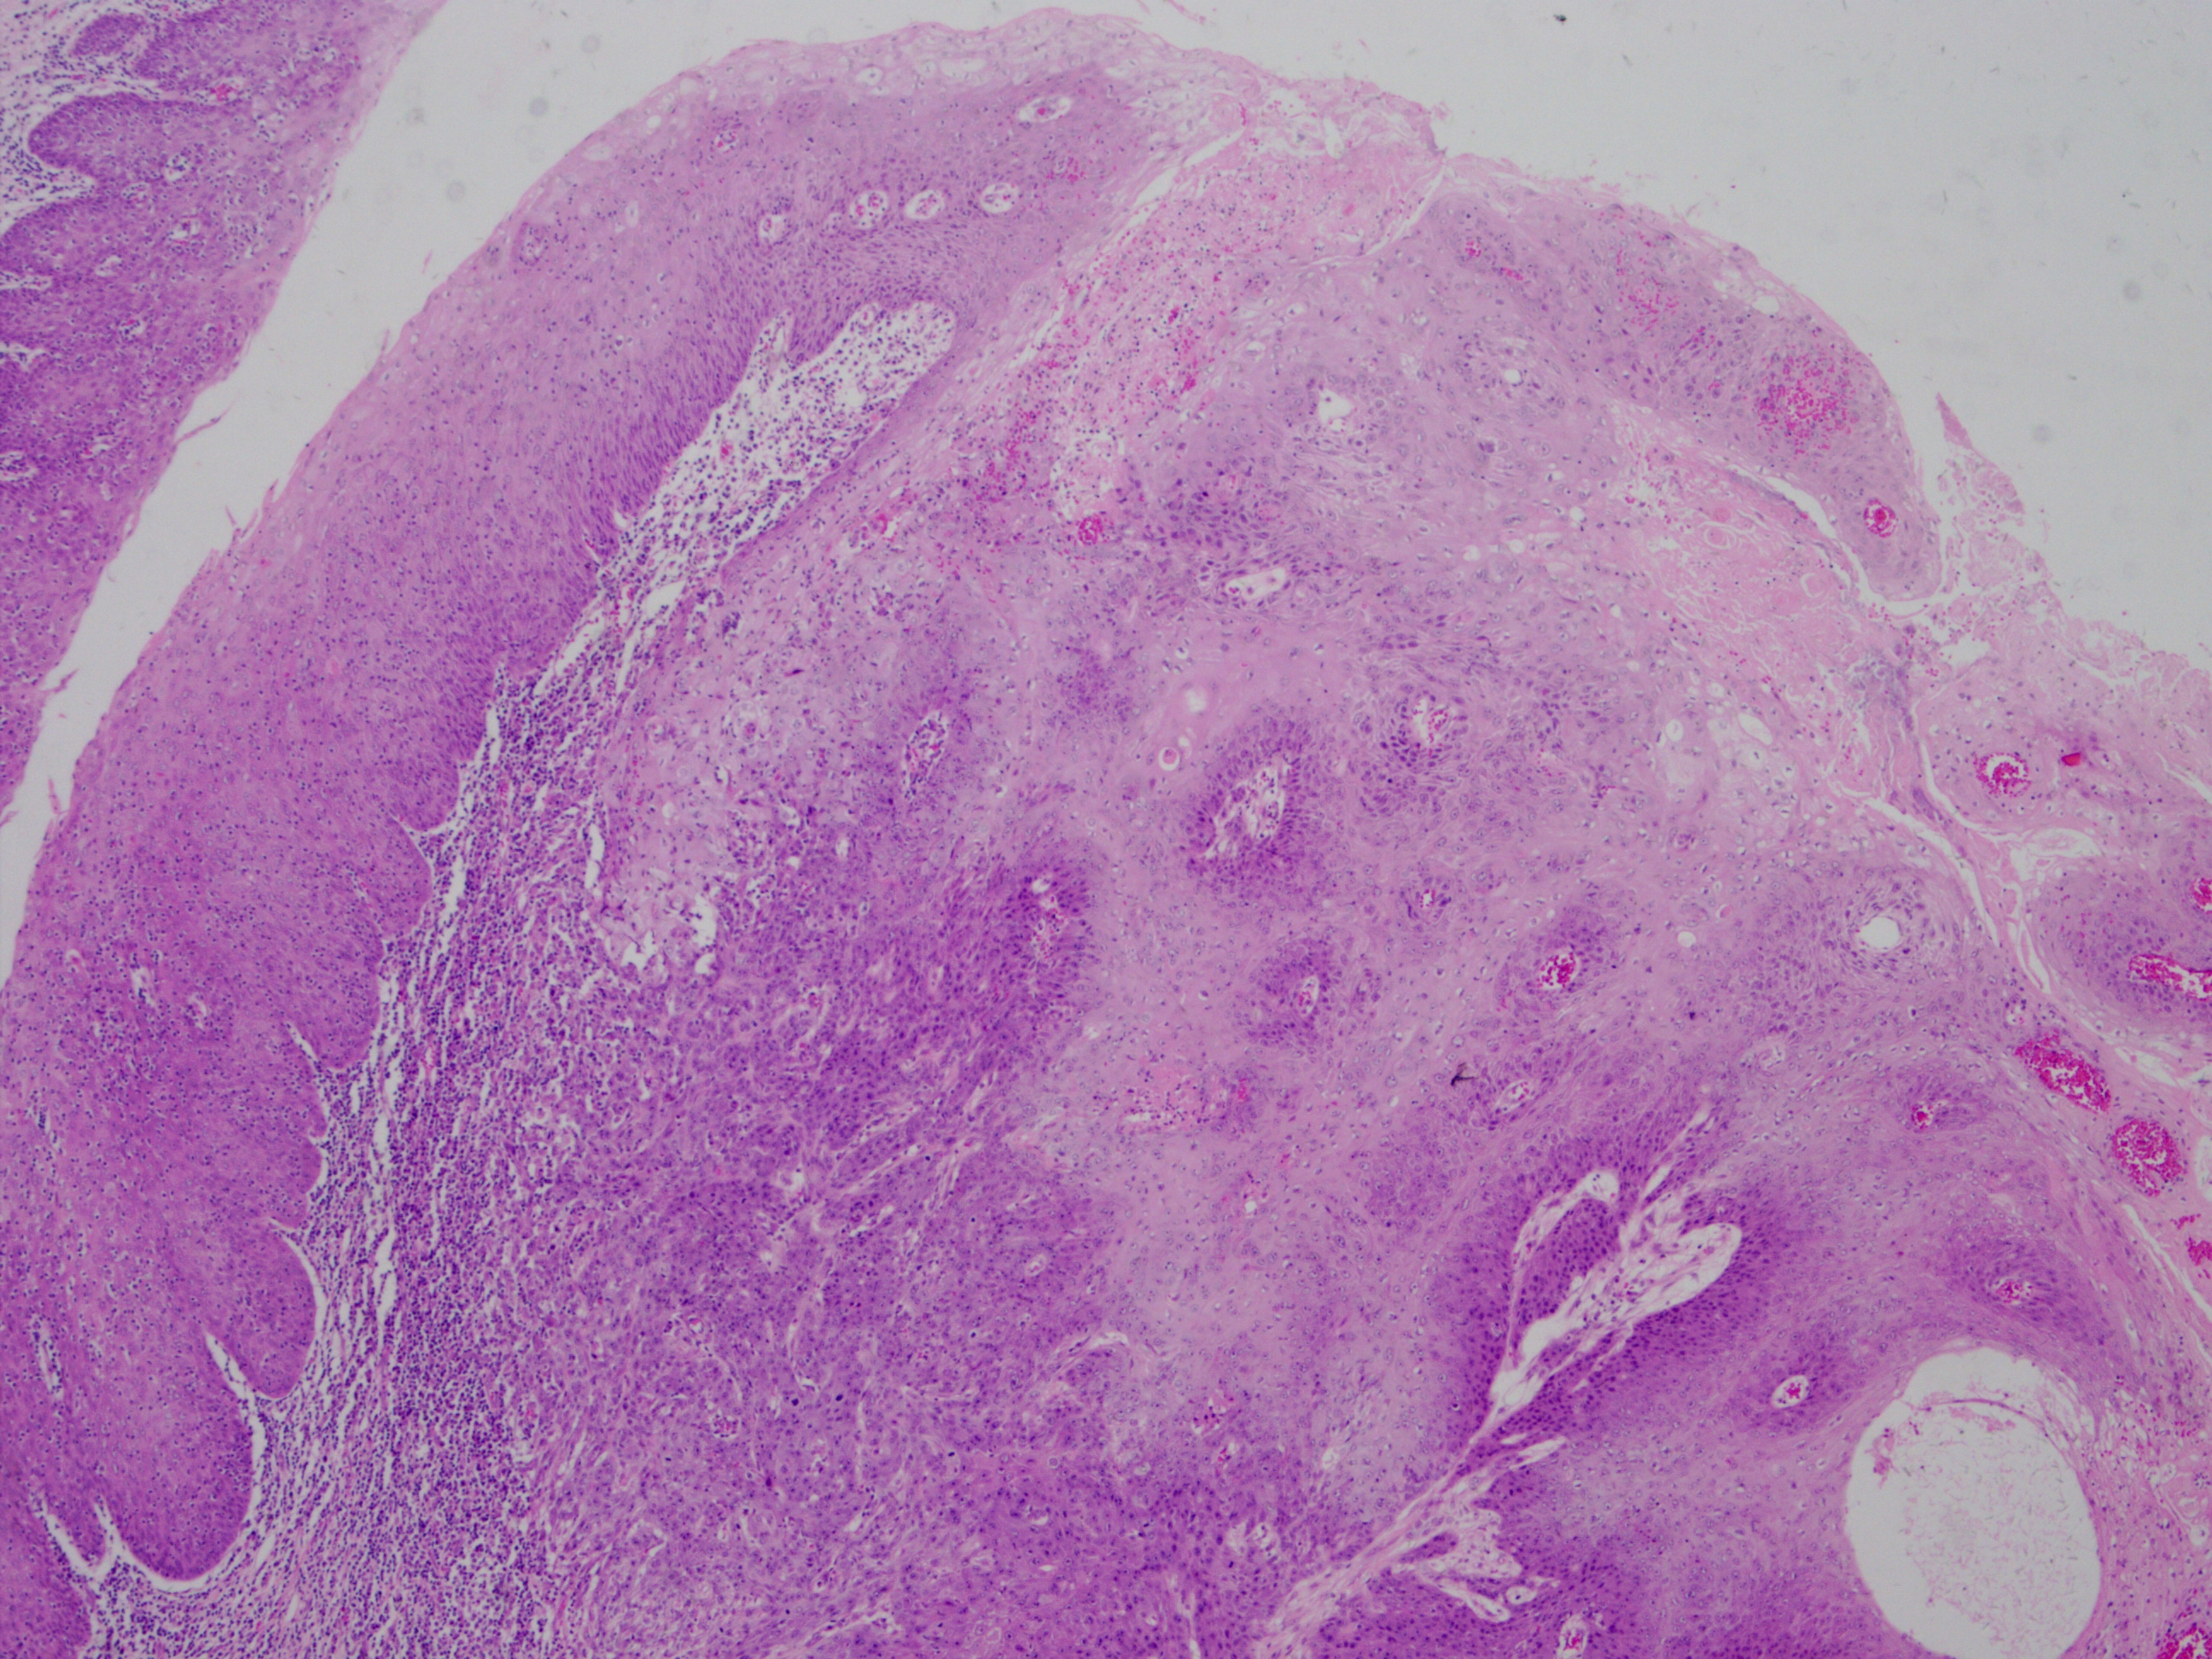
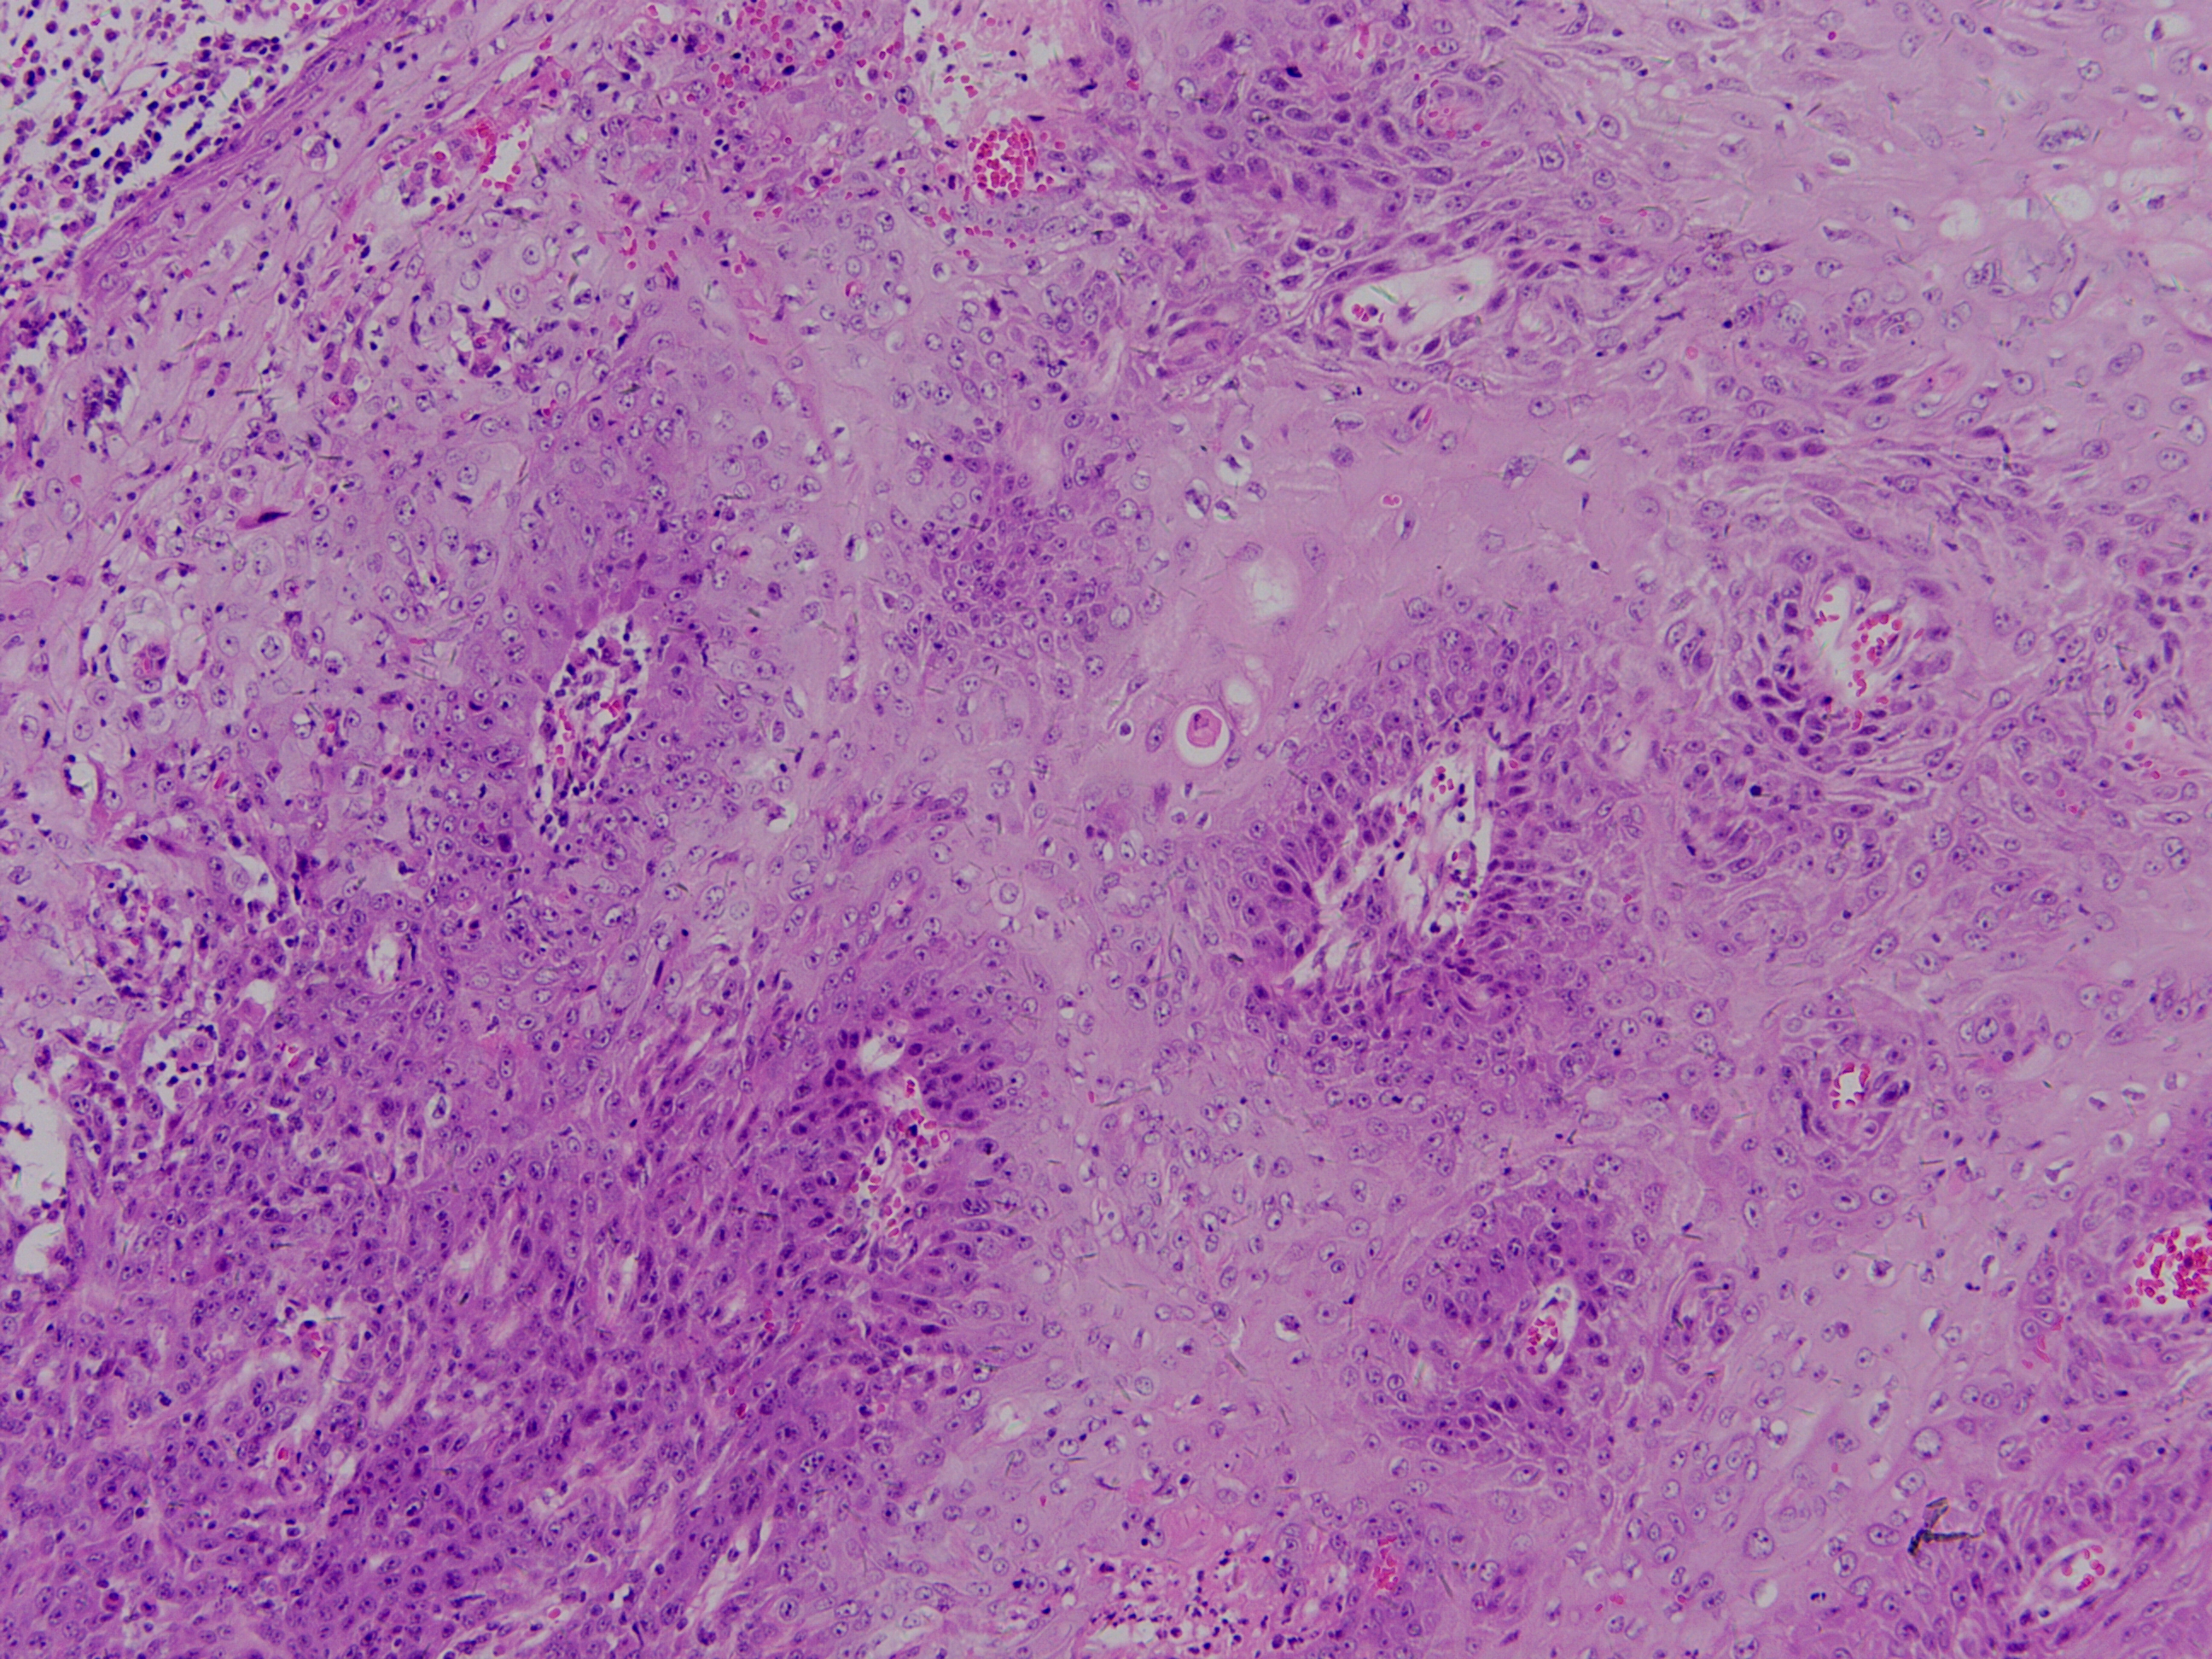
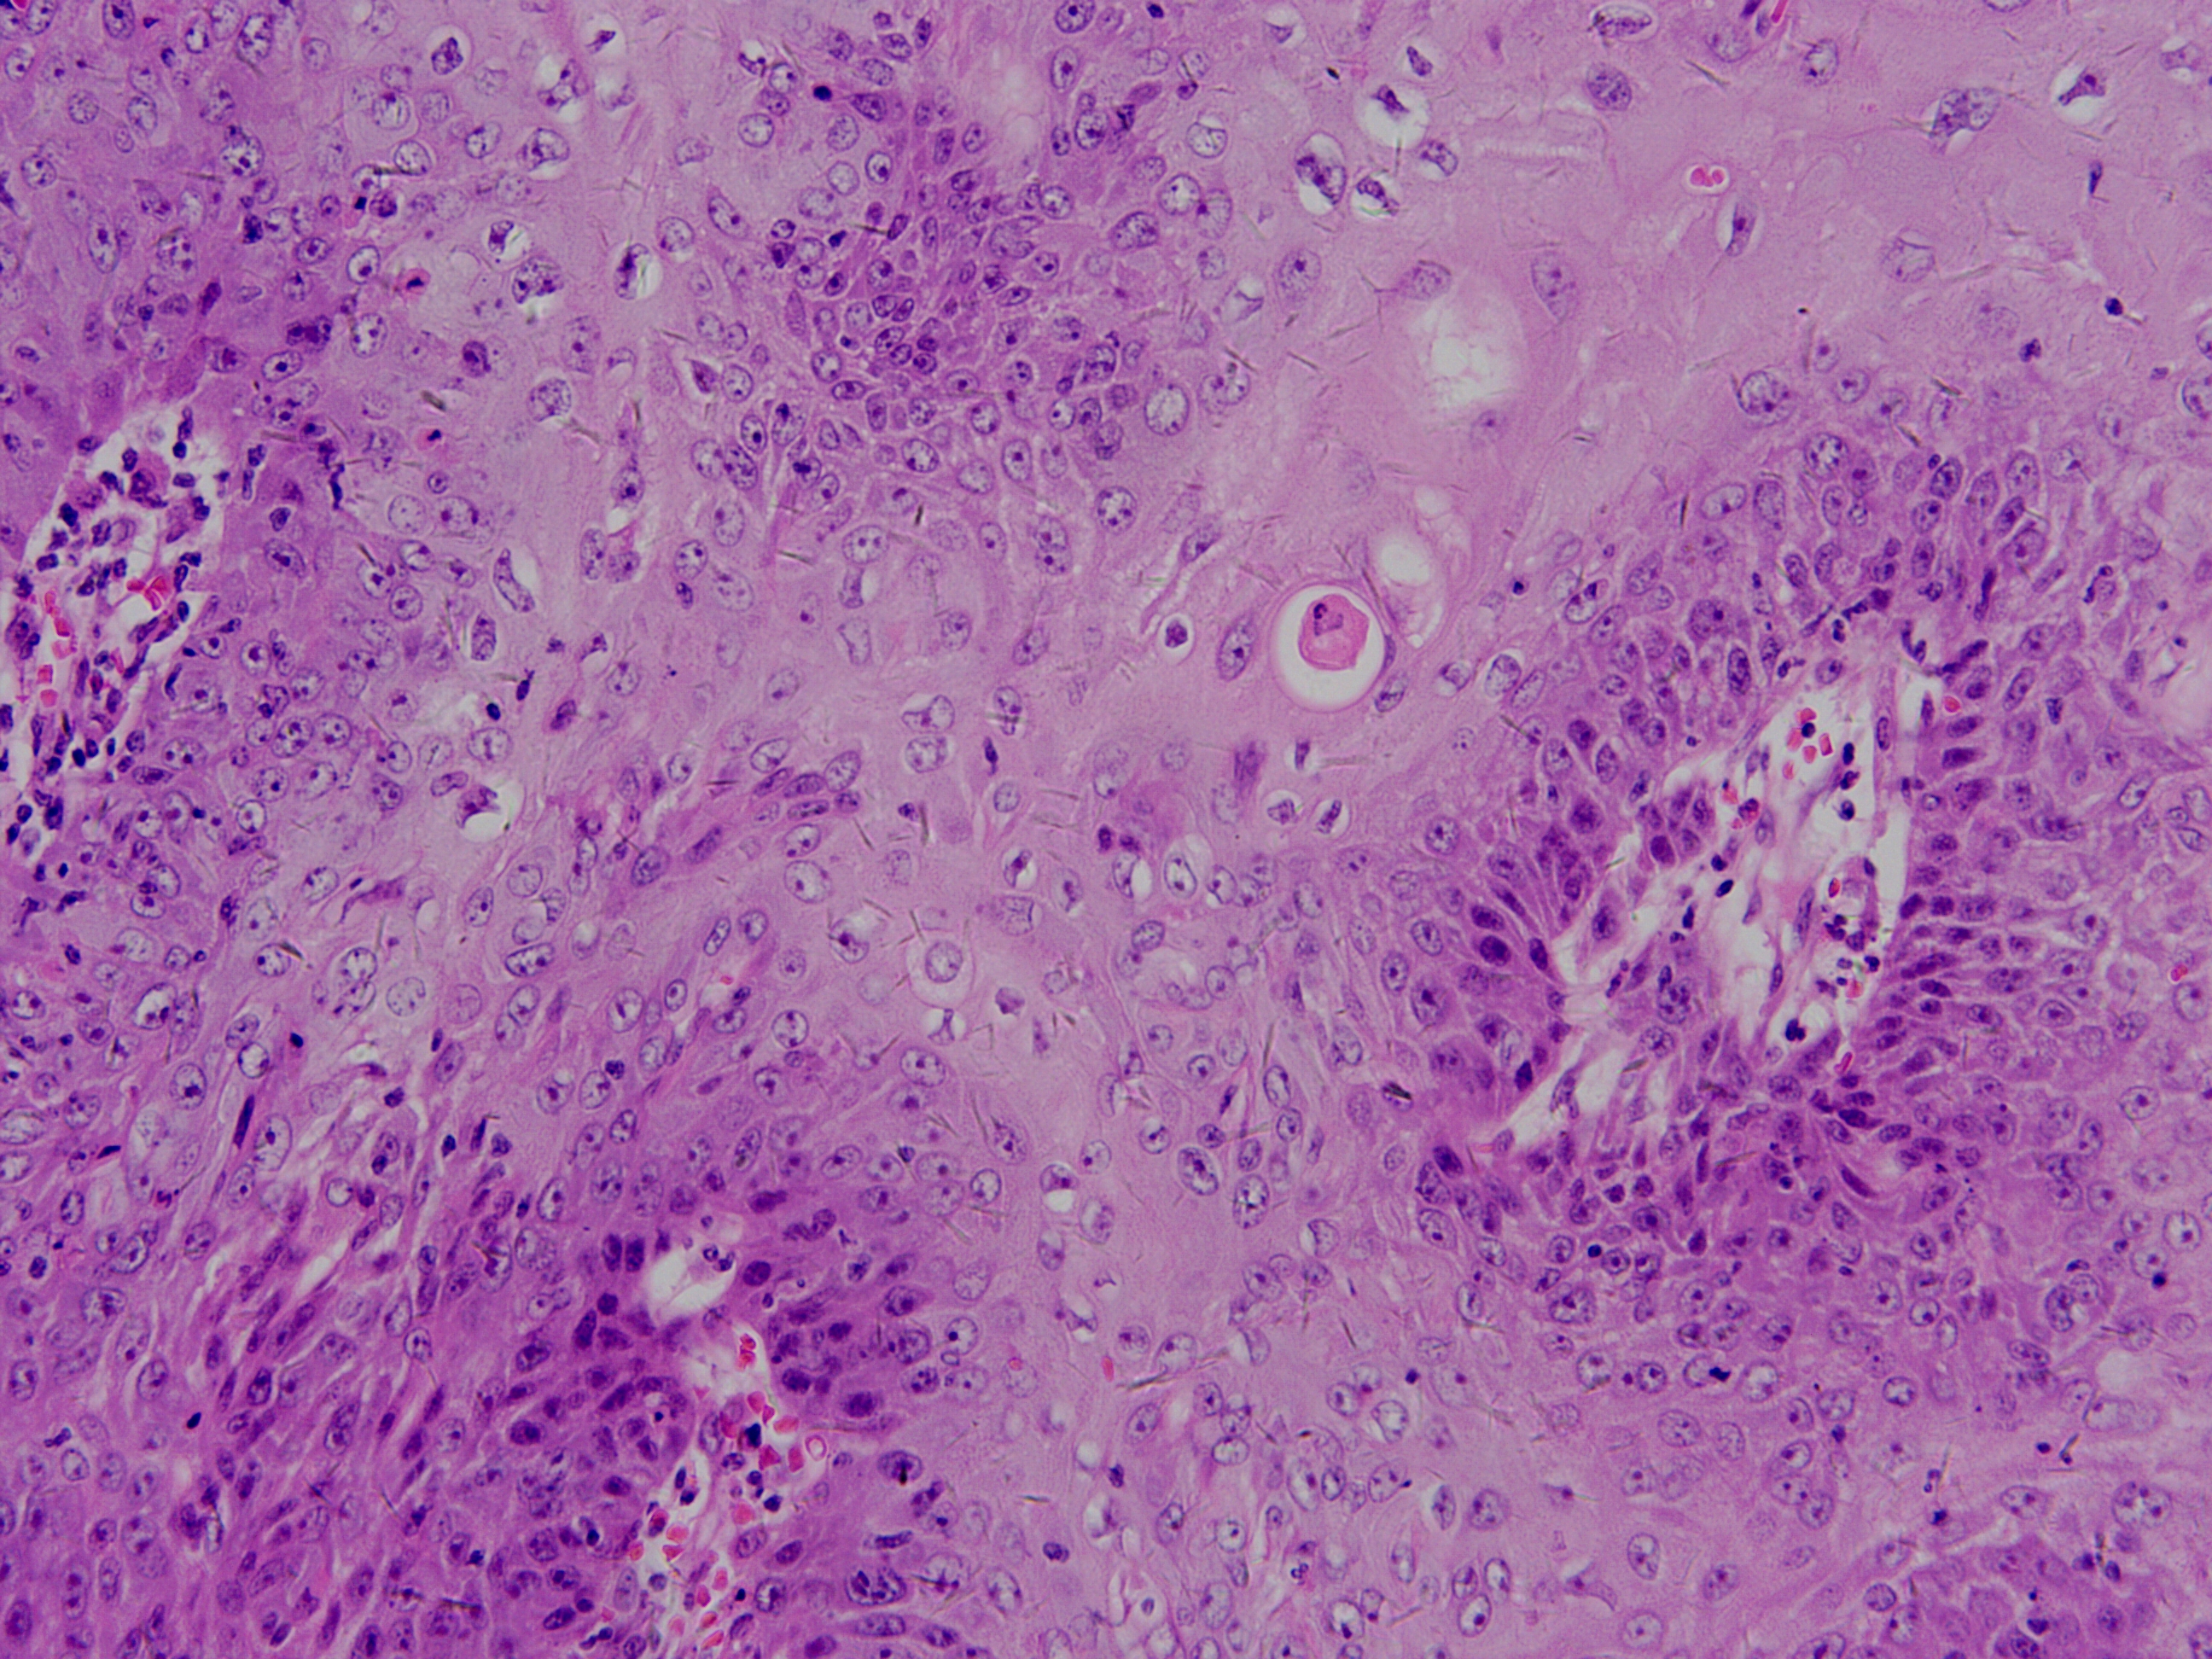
Formalin-fixed, paraffin-embedded tissue from the gingiva or jaw, stained with H&E; three views of one area from the lesion with objectives of 4×, 10× and 20×, in that order.
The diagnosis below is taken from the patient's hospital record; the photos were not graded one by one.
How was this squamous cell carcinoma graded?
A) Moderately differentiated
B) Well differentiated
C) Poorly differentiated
Answer: A) Moderately differentiated.